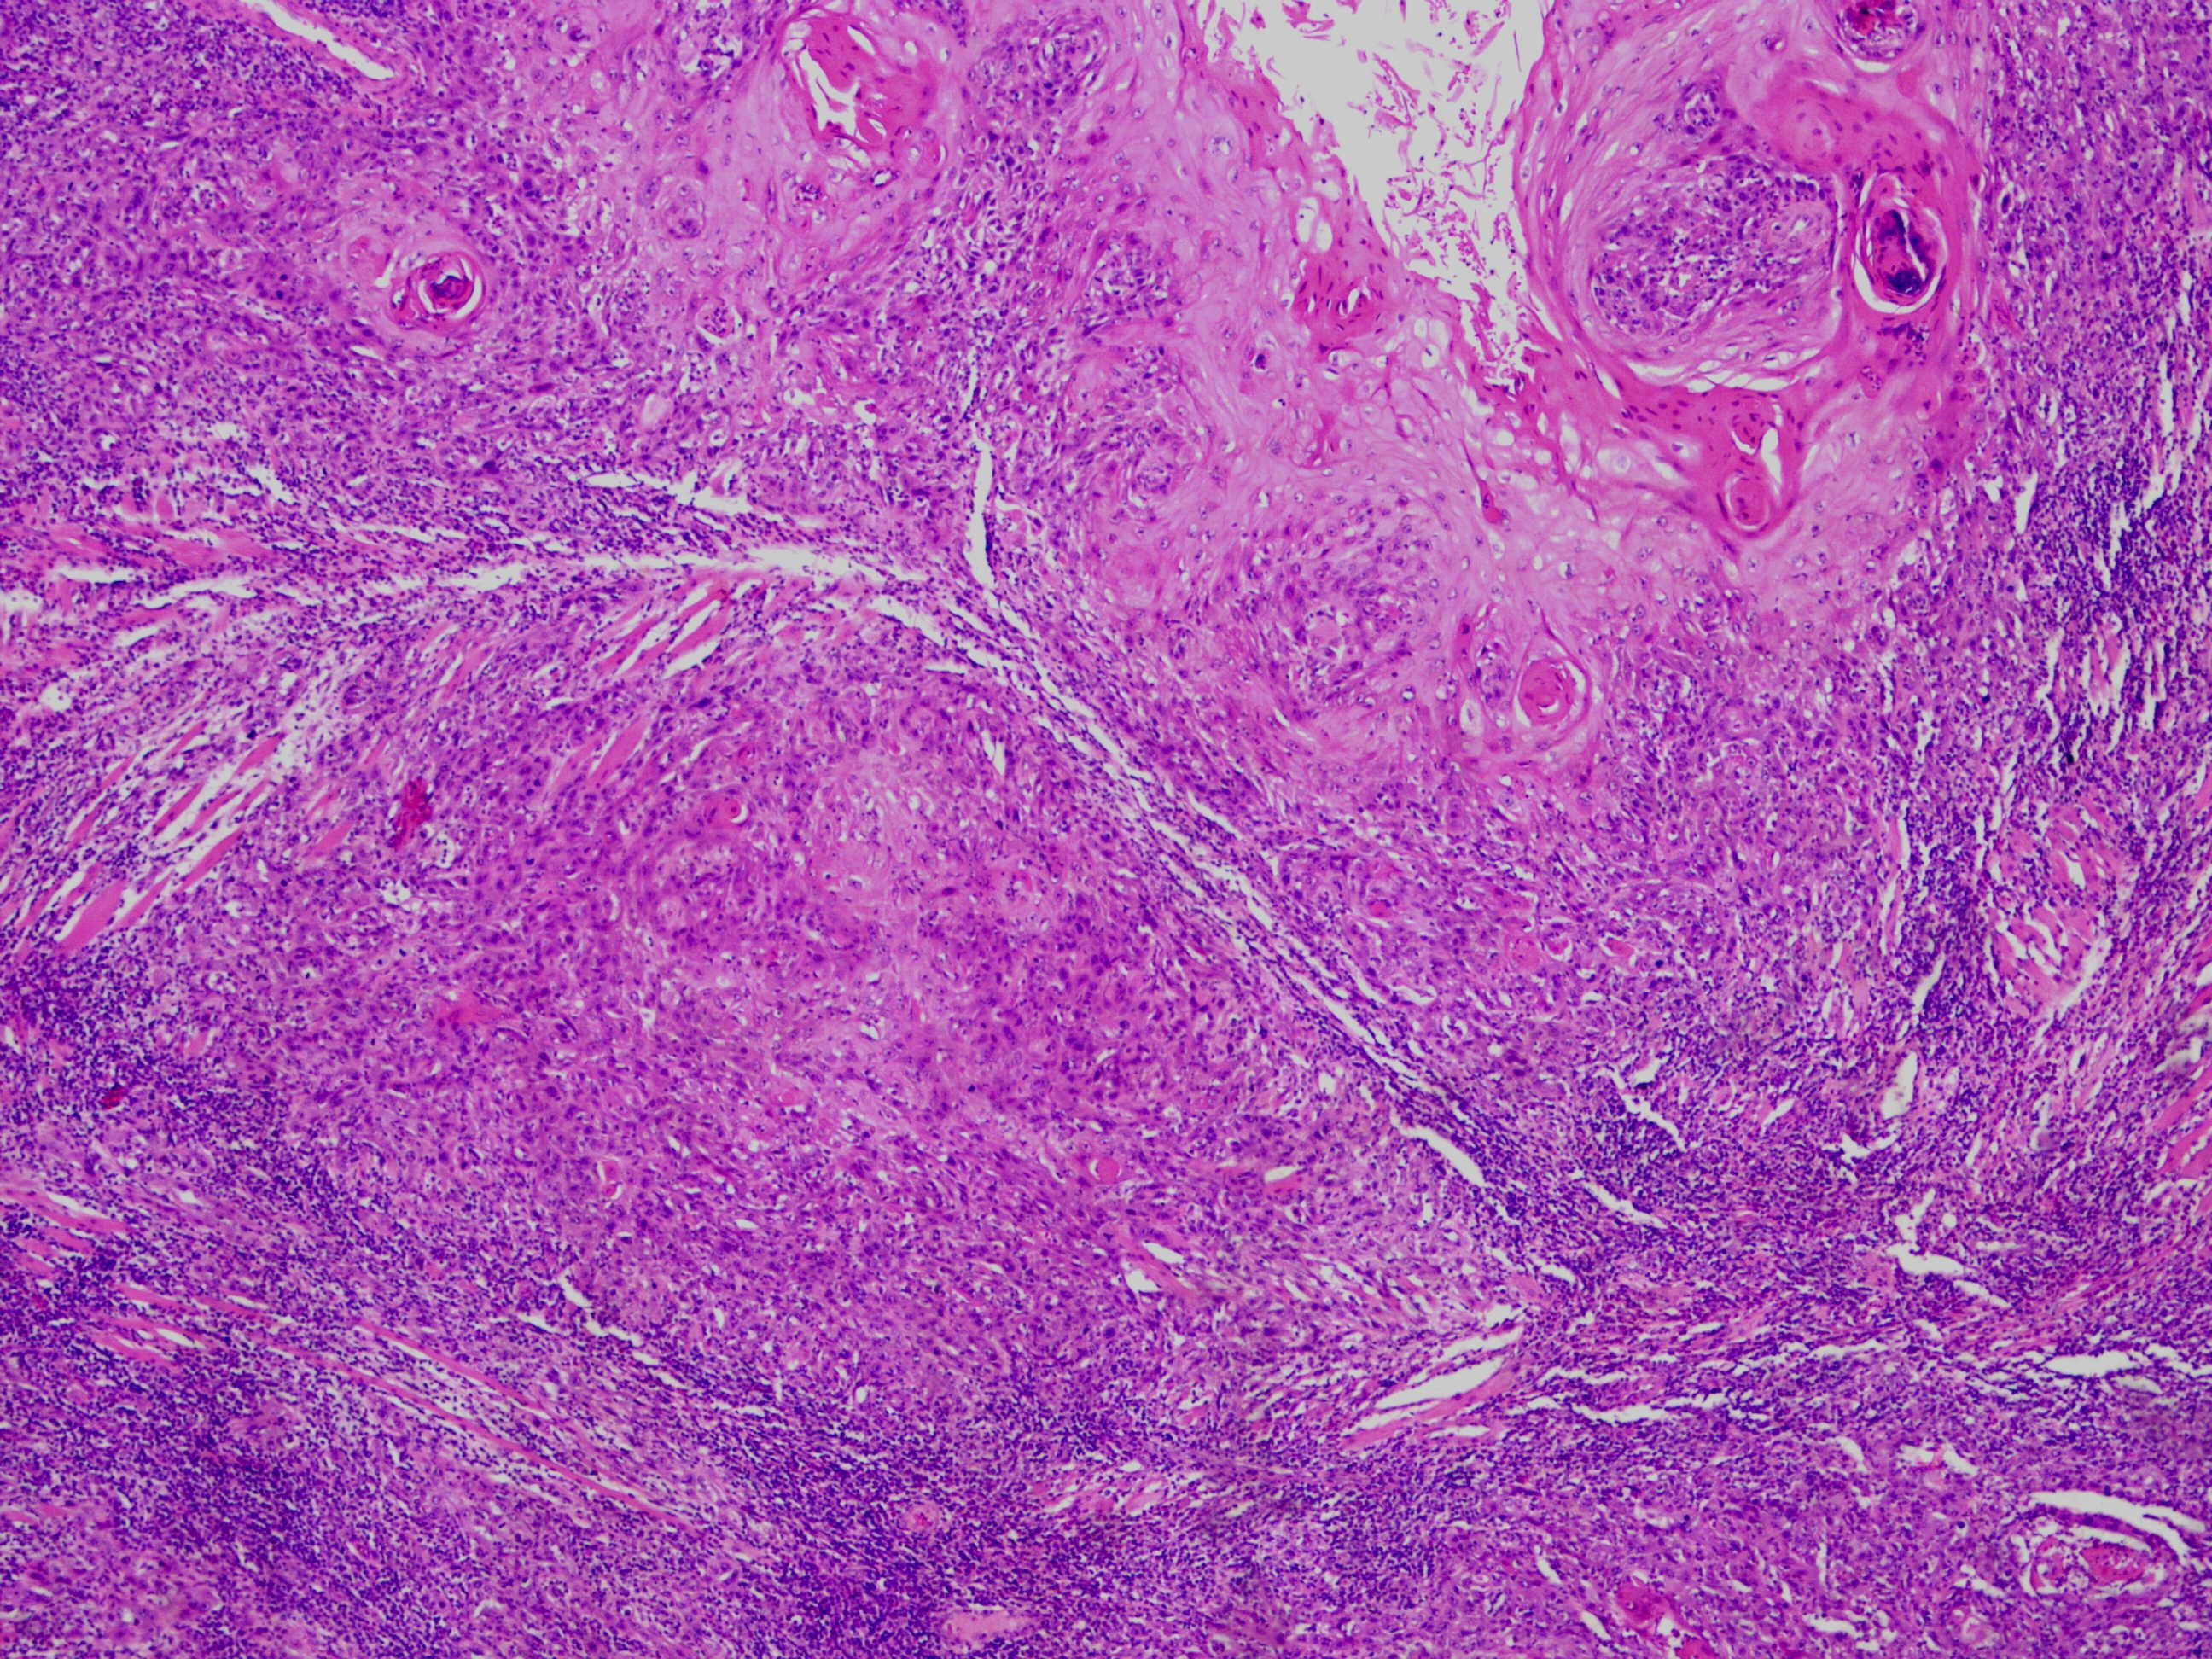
Figure 1. H&E, ×40.
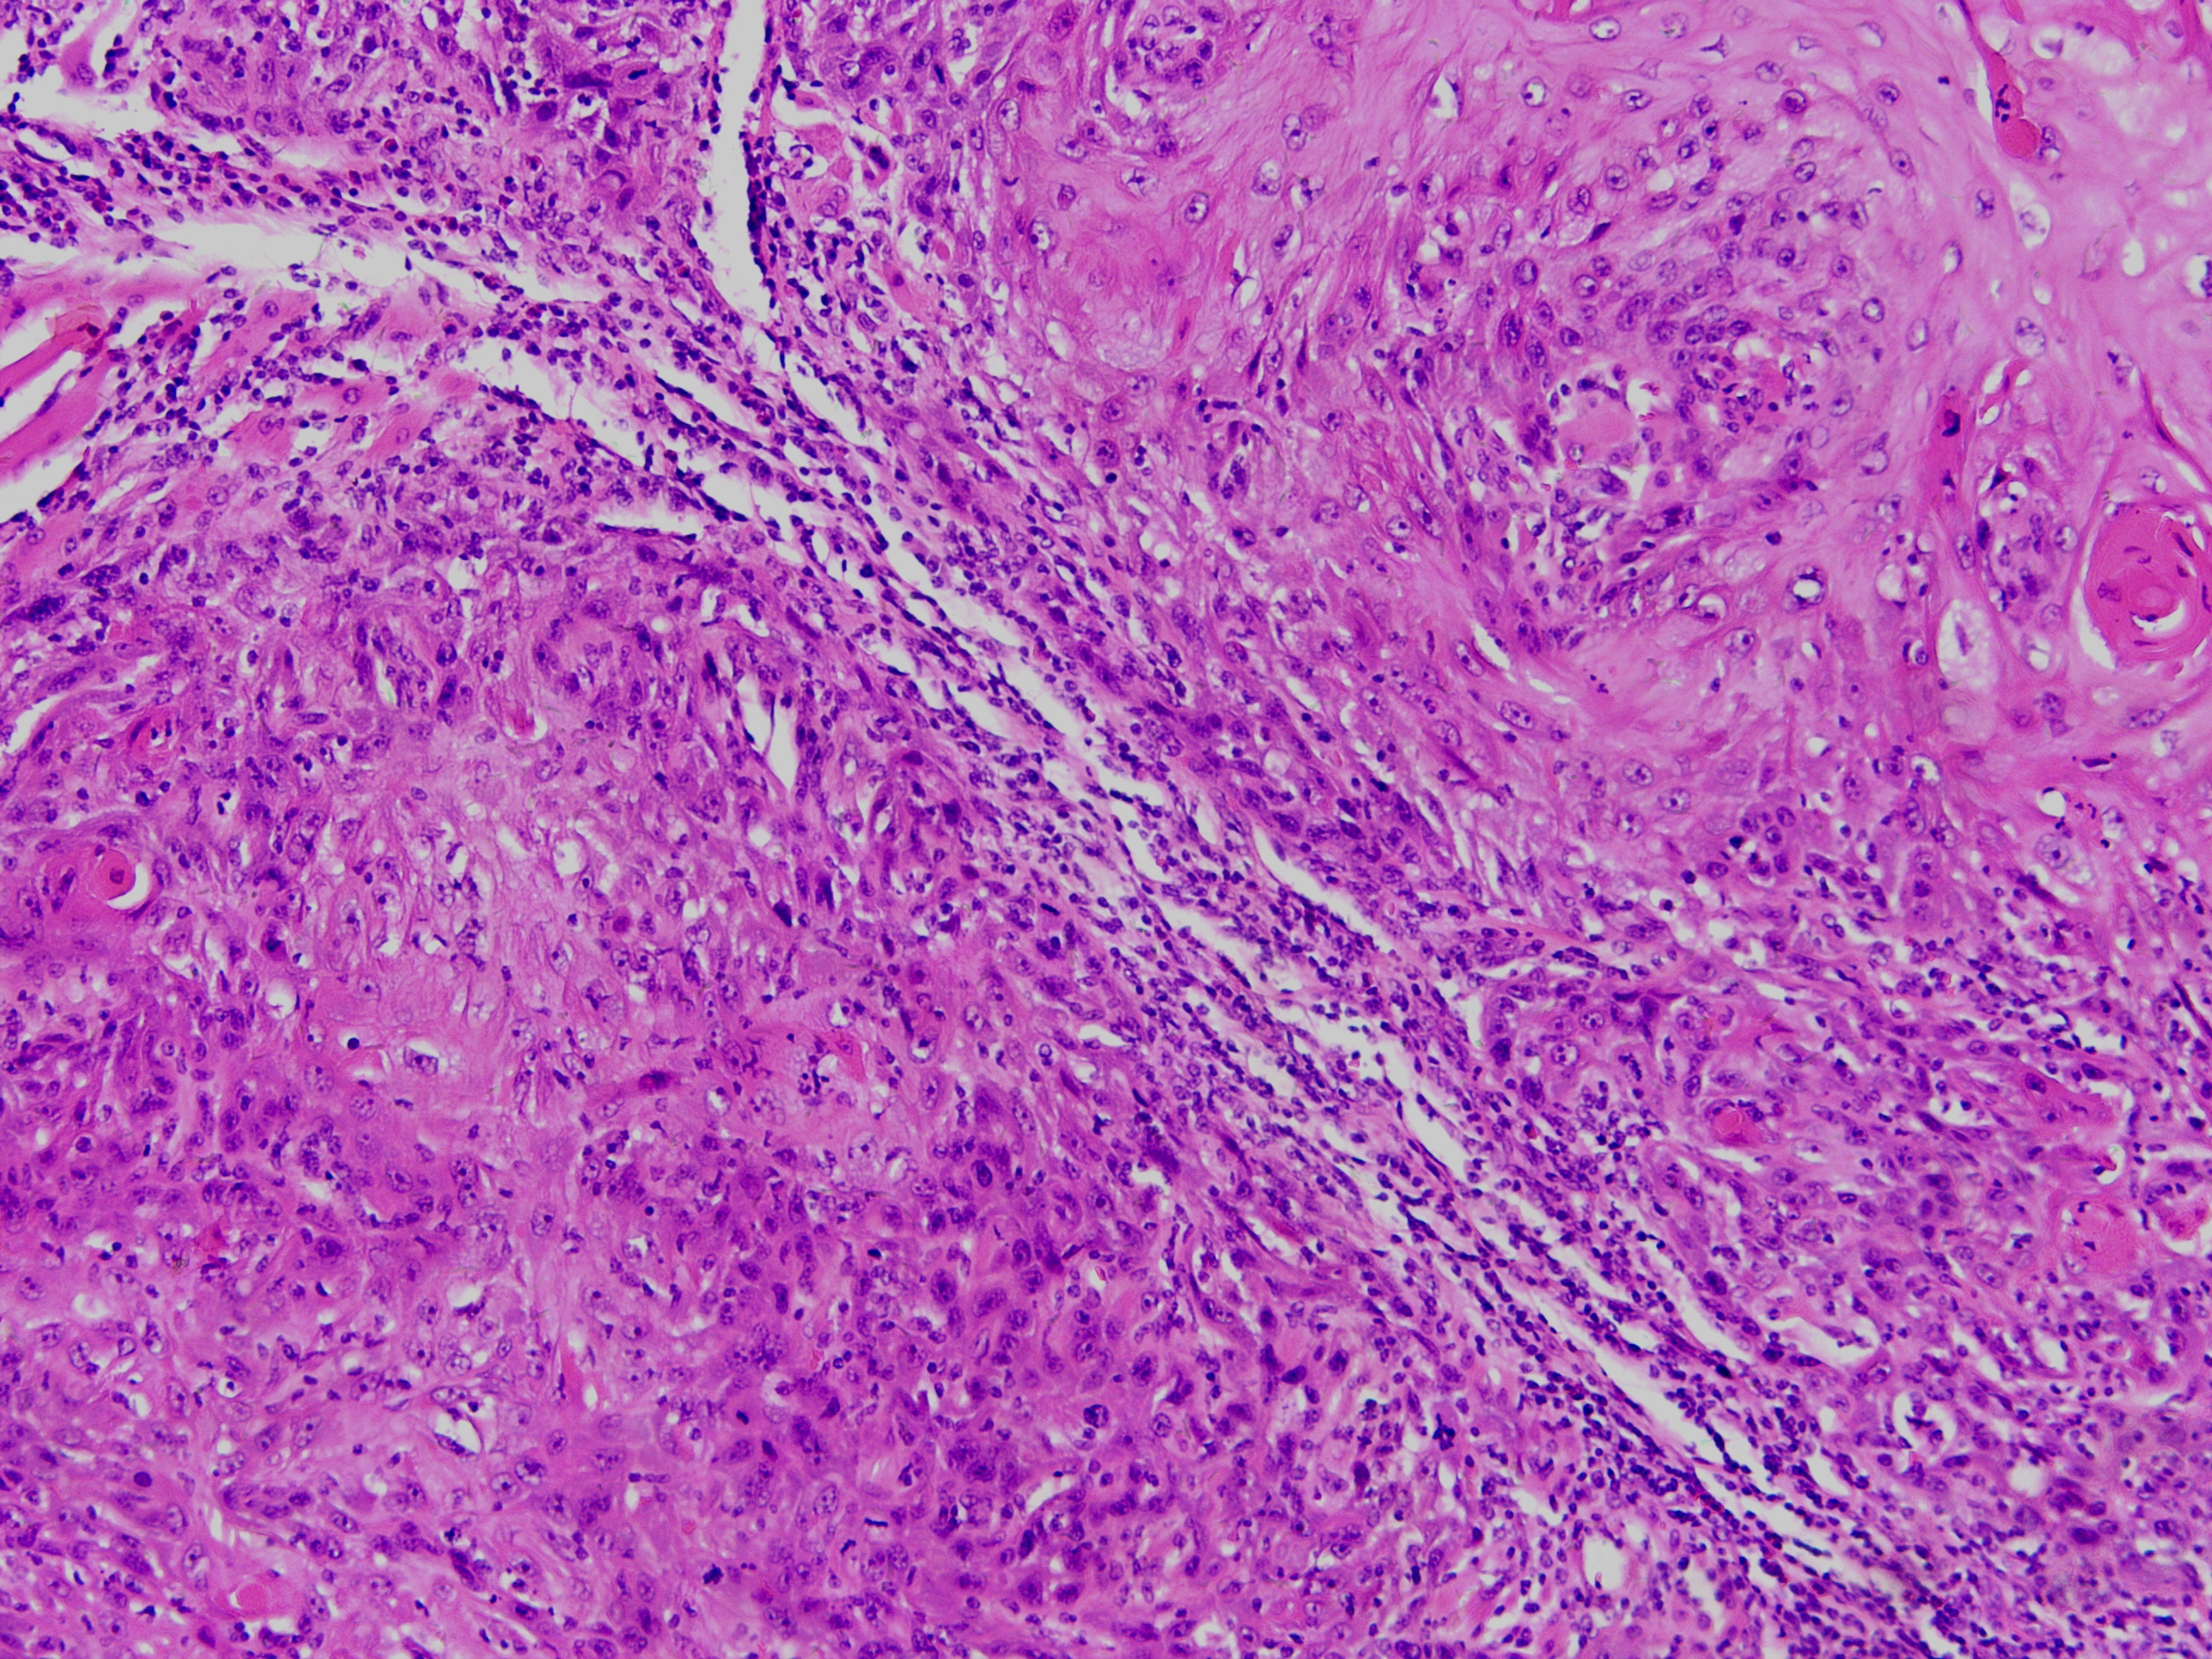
Figure 2. H&E, ×100.
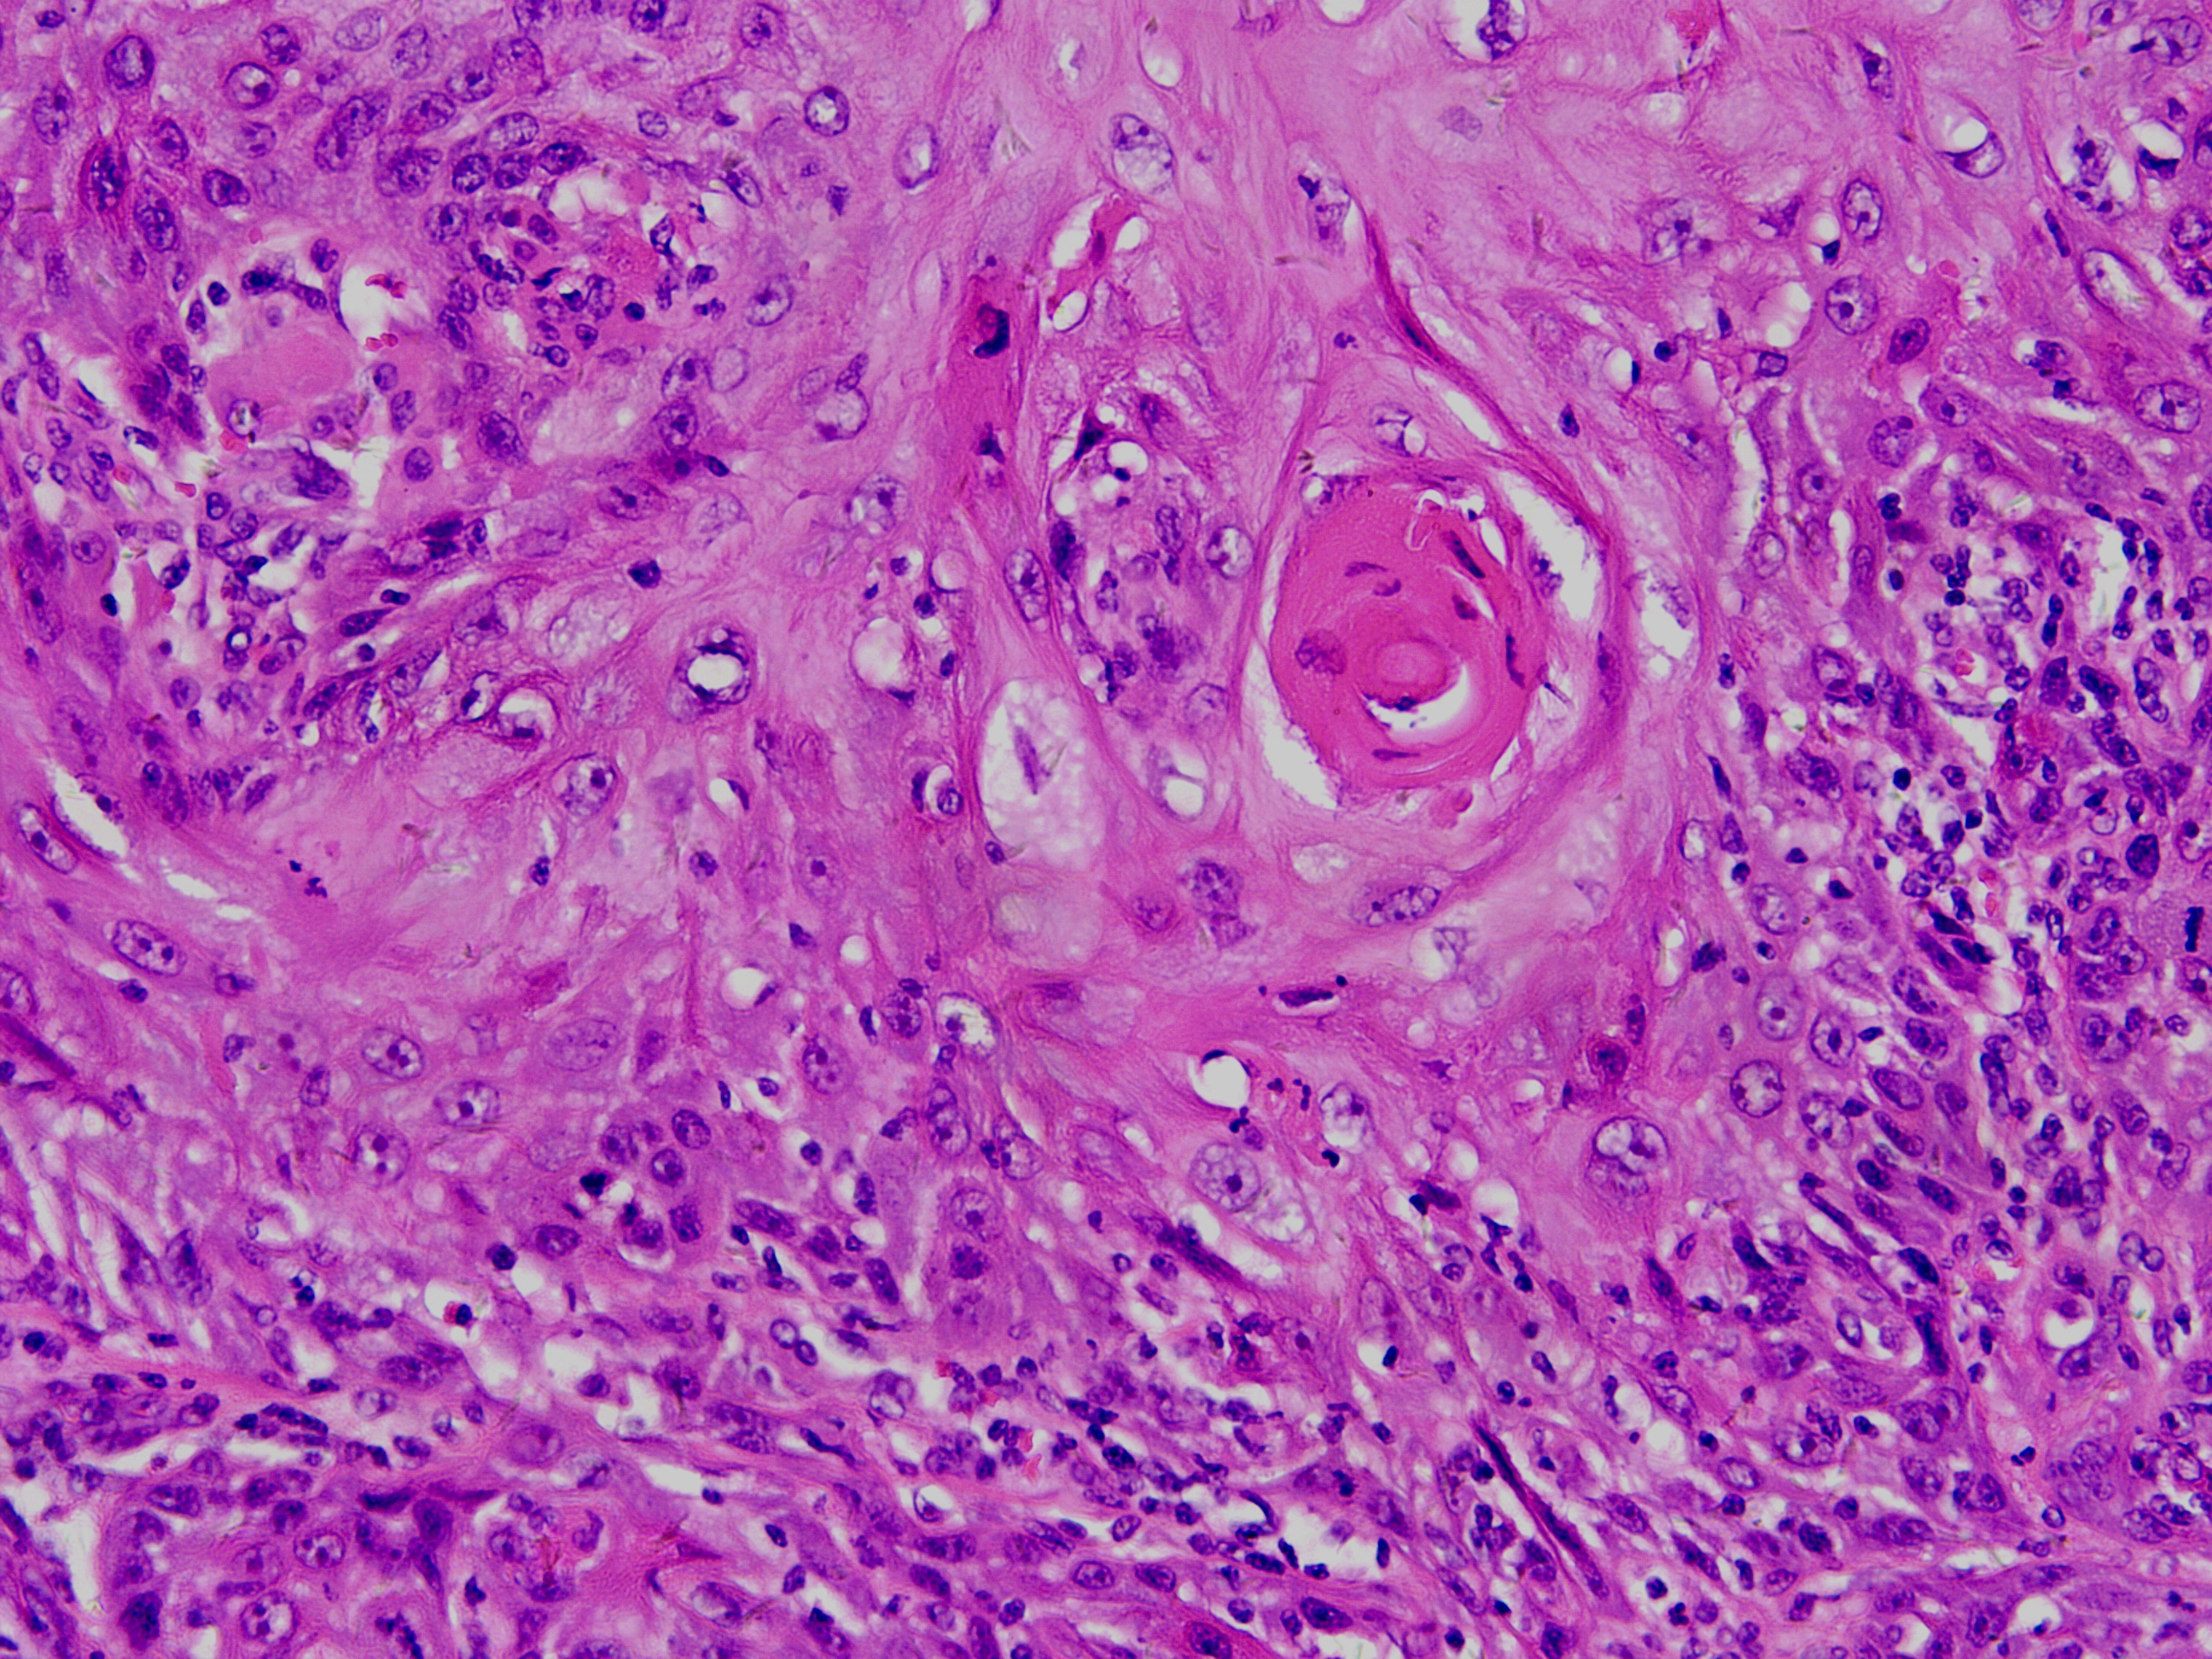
Figure 3. H&E, ×200.
Paraffin section from the tongue, H&E: three microscope photos from the center of the lesion.
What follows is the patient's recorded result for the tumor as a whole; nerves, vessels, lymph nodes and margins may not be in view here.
Diagnosis: squamous cell carcinoma
Tumor differentiation: moderately differentiated
Vascular invasion: not noted
Perineural invasion: not noted
Lymph node metastasis: not noted
Surgical margin: clear of tumor